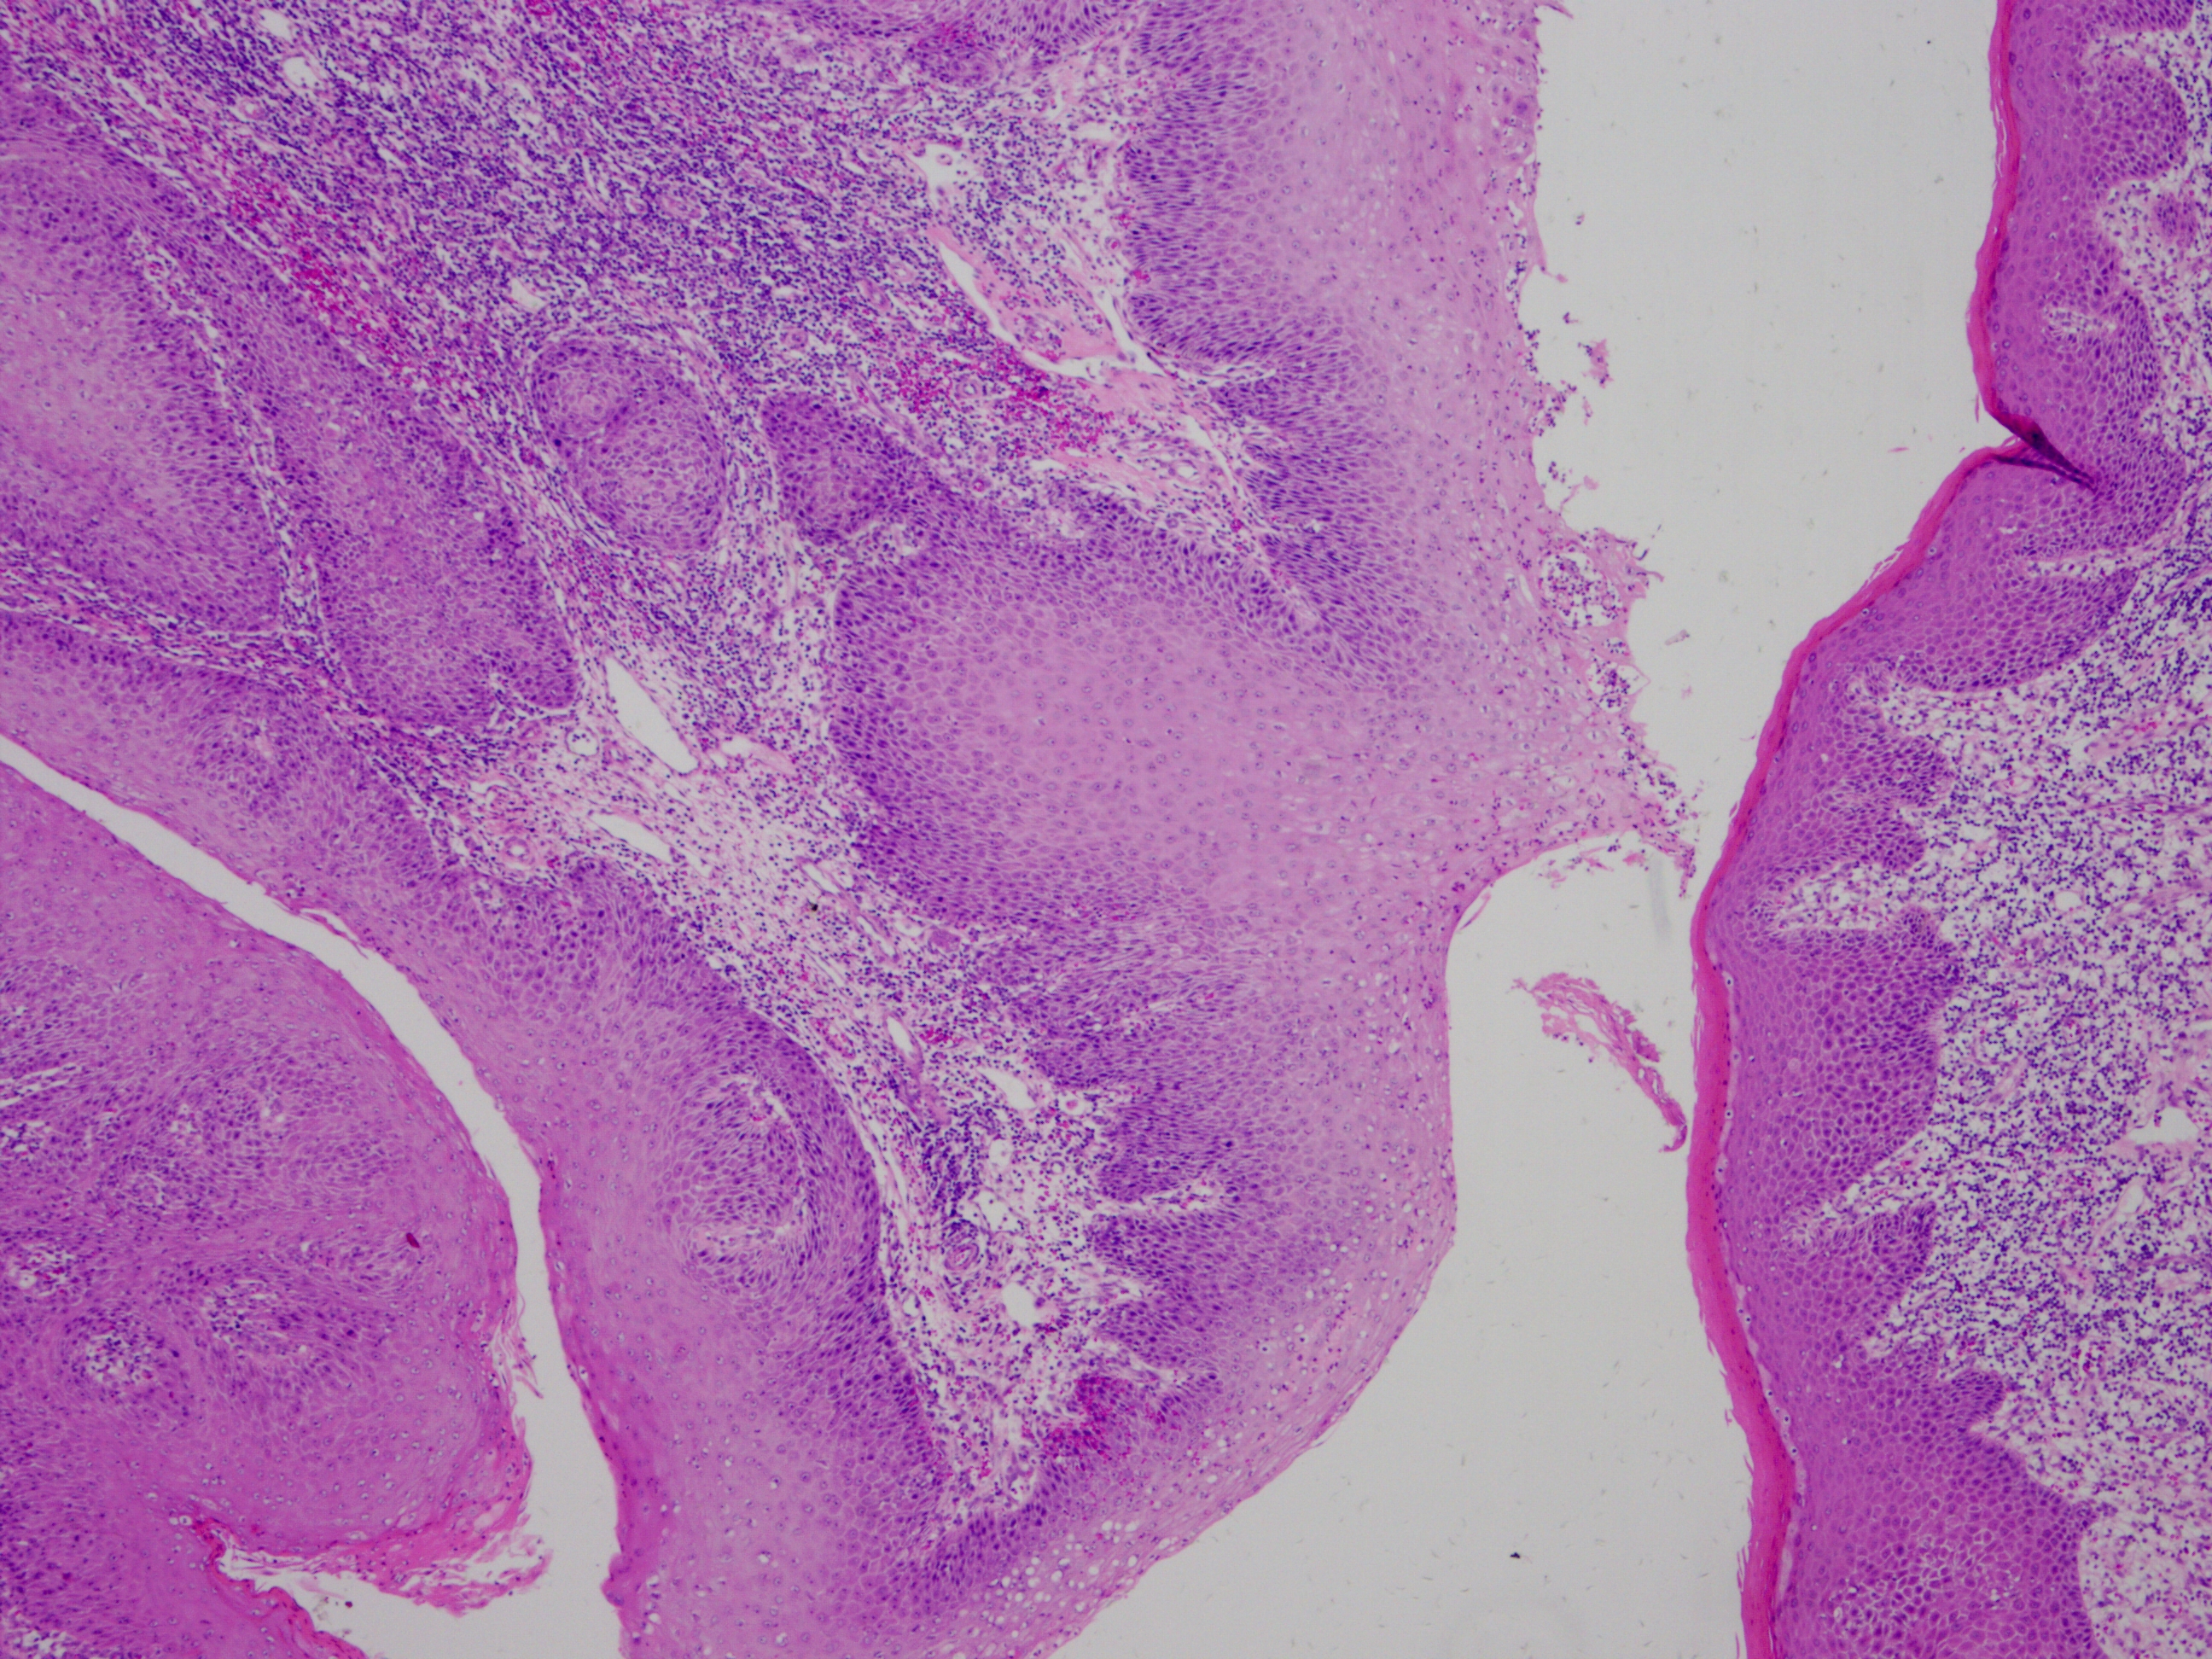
Image 1: H&E stain, original magnification x40.
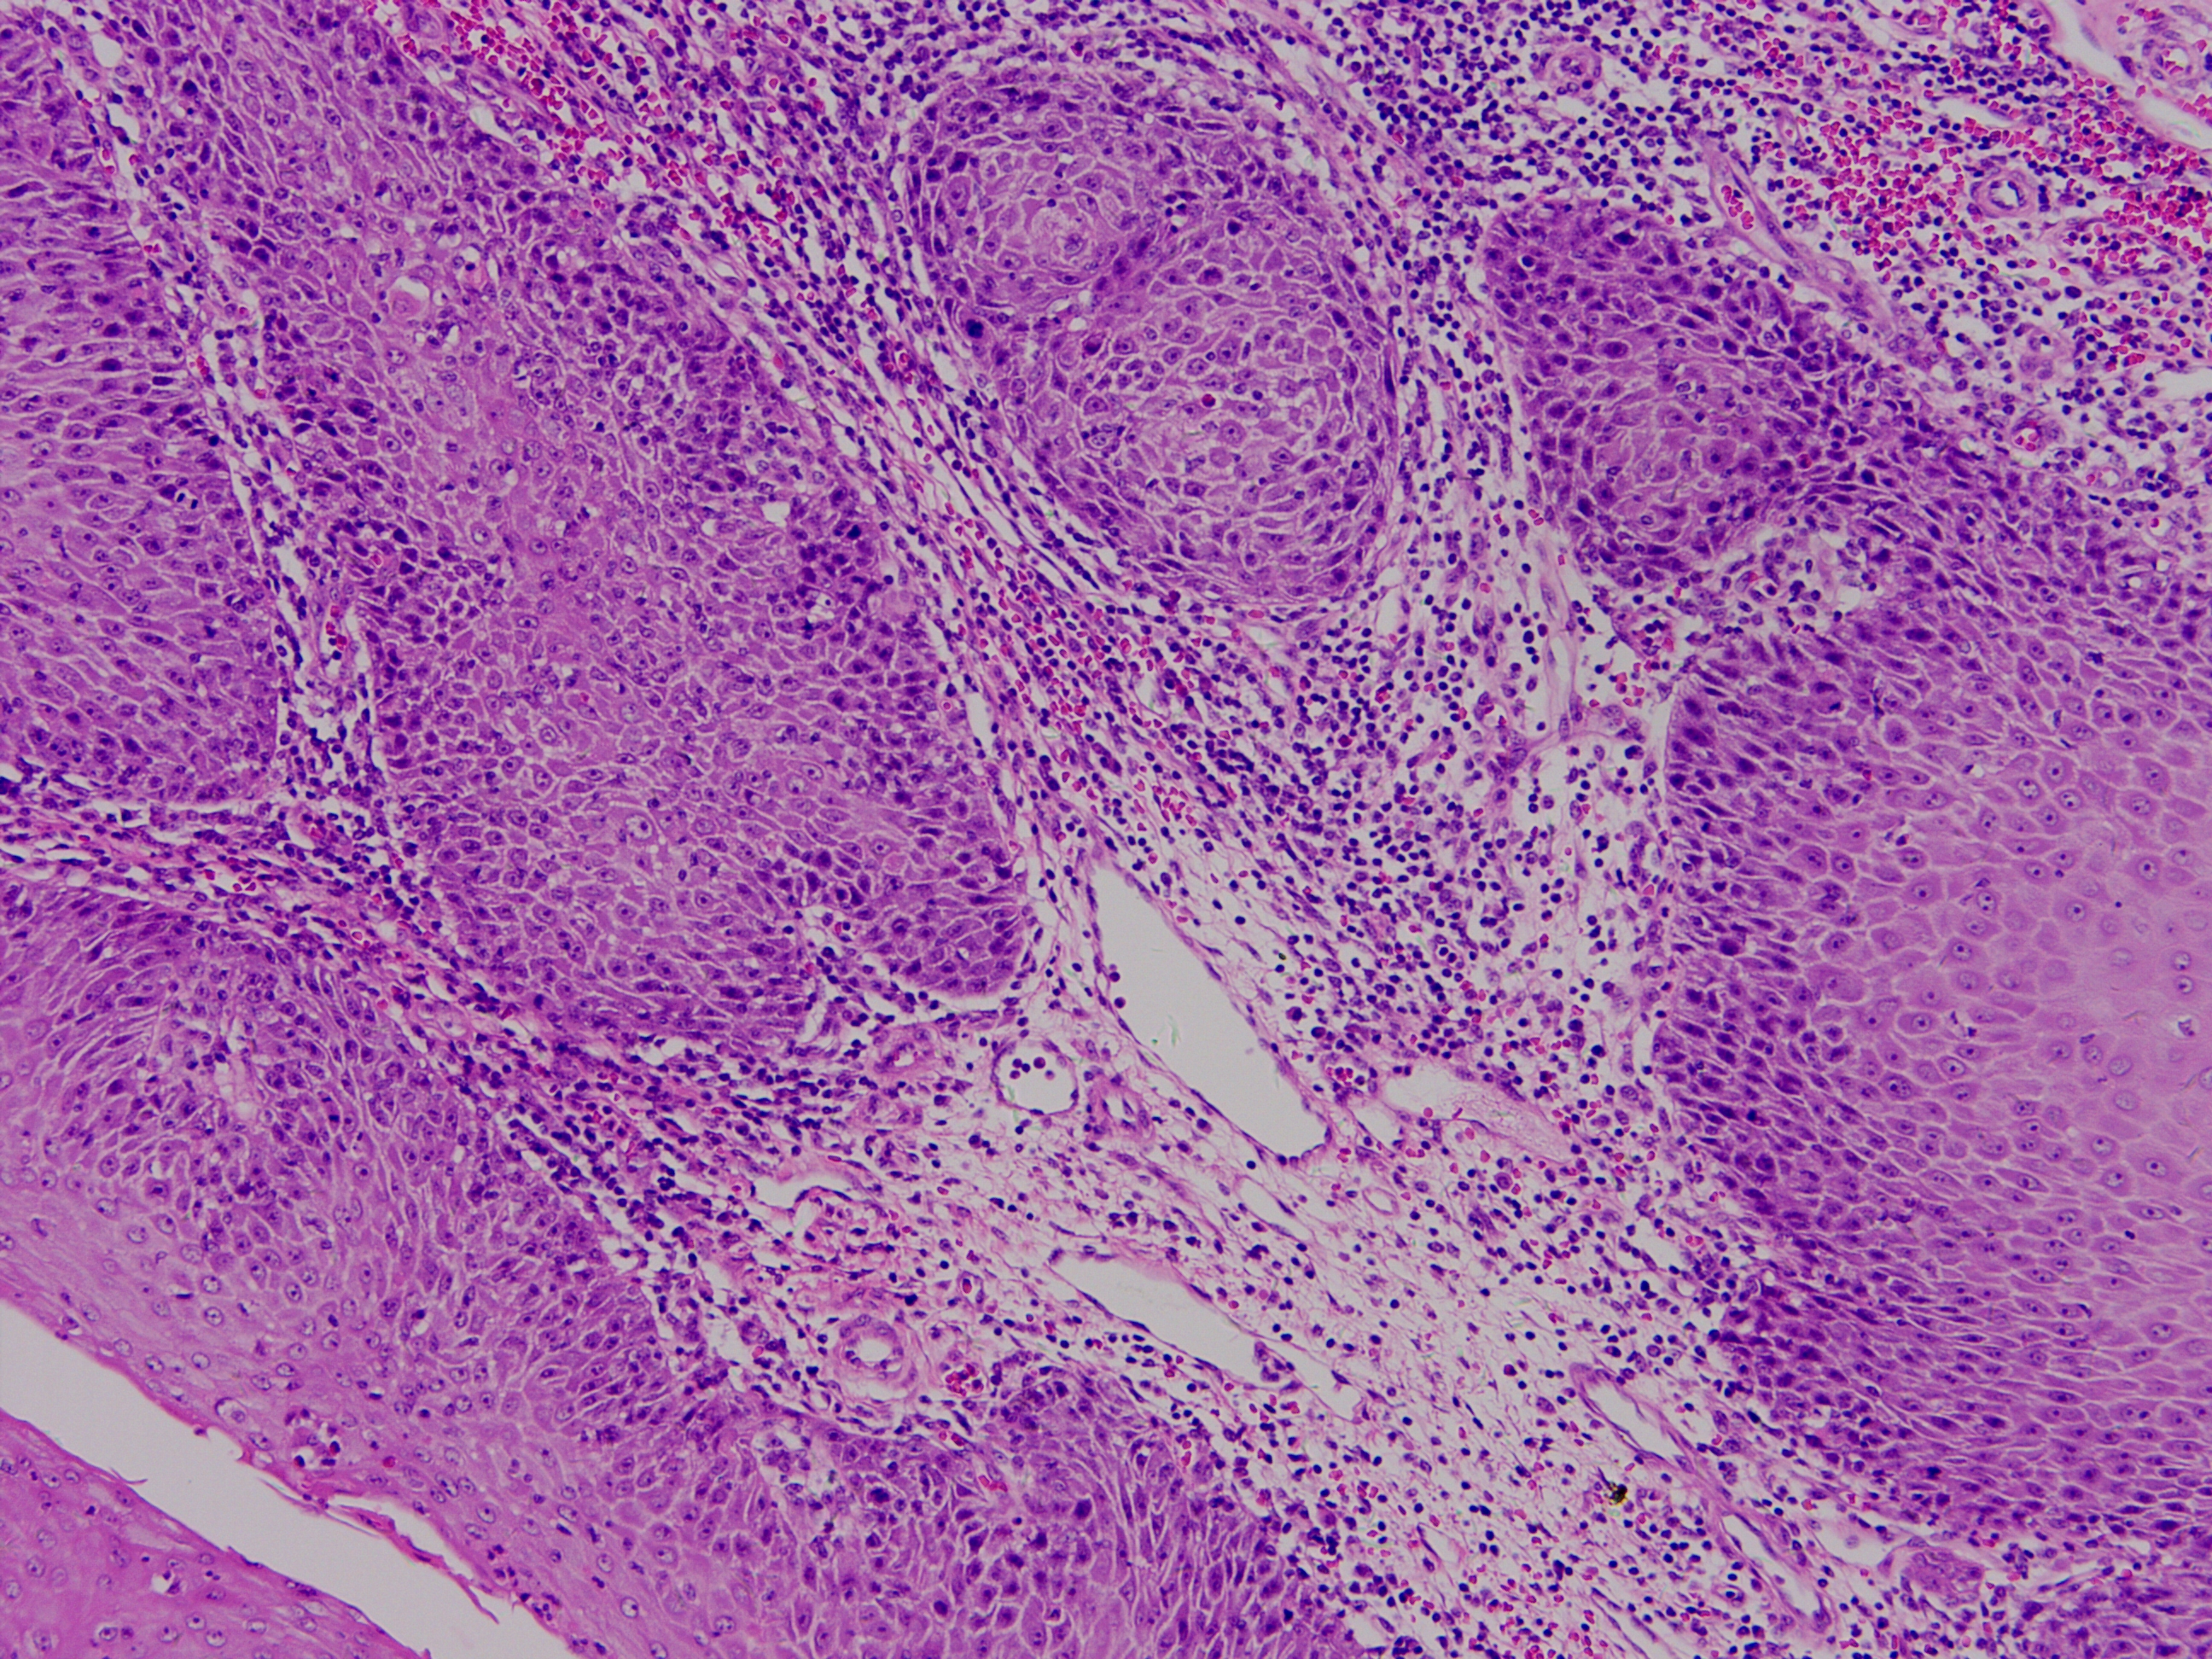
Image 2: H&E stain, original magnification x100.
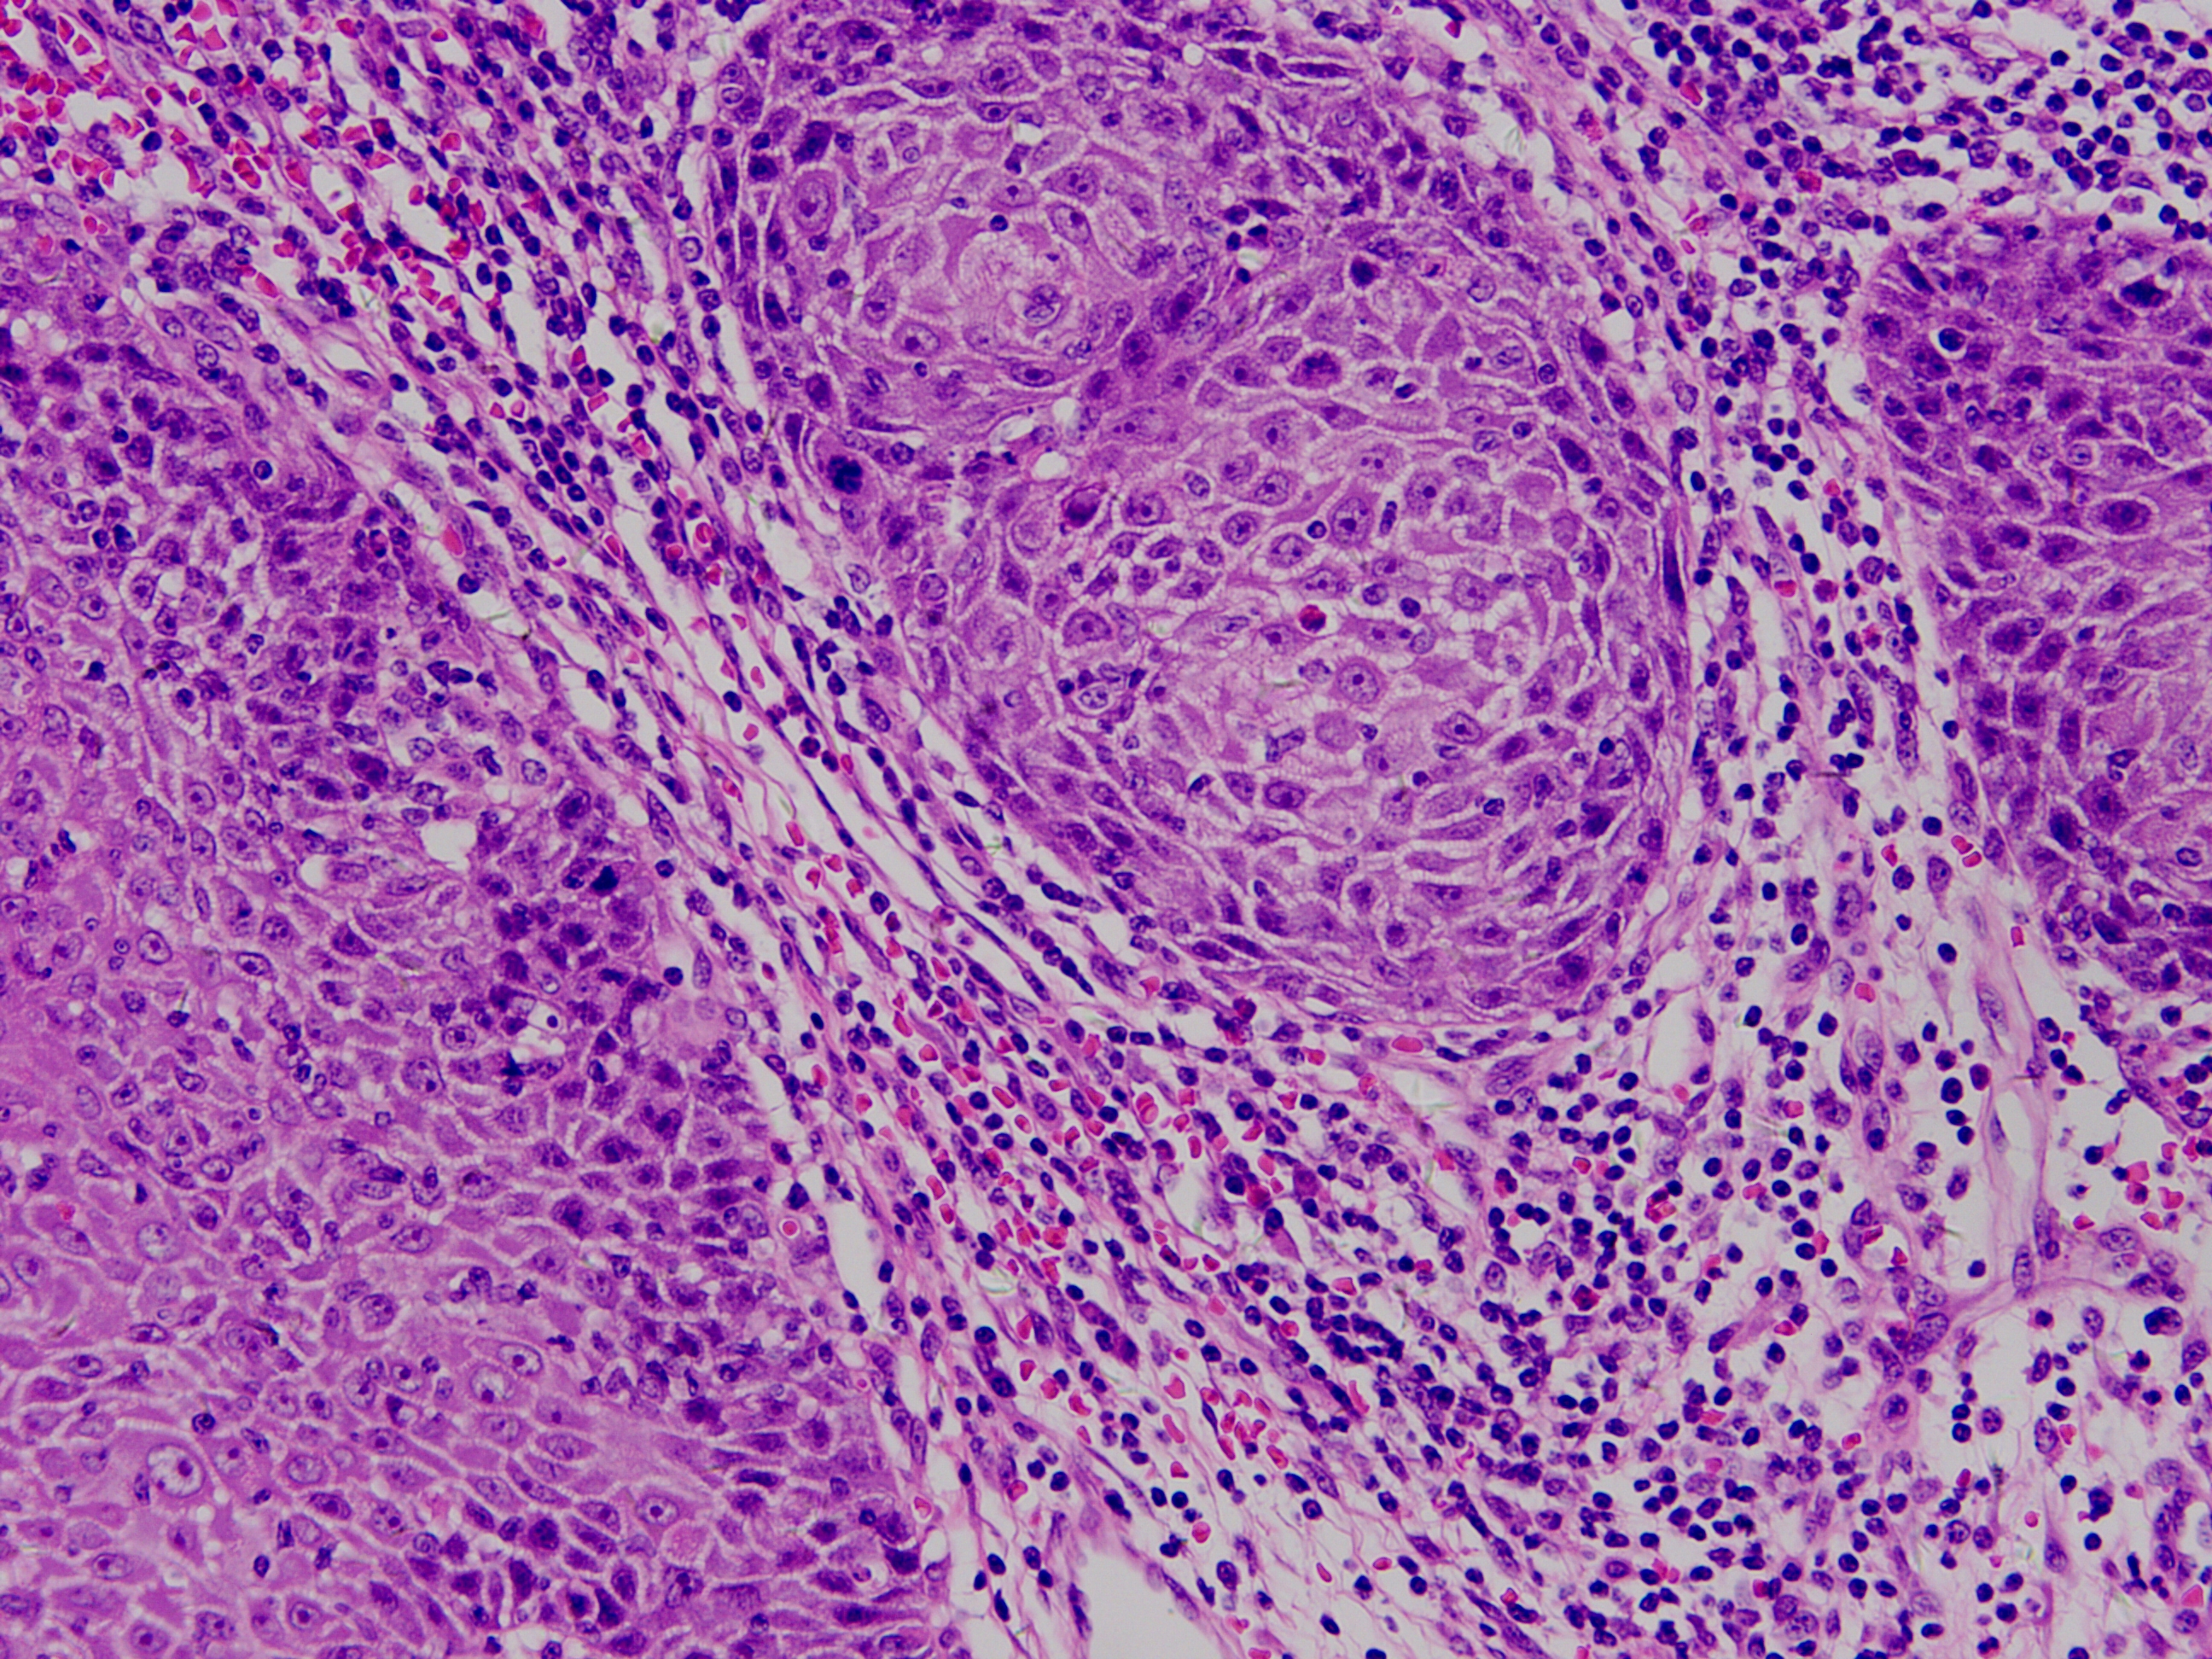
Image 3: H&E stain, original magnification x200.
Light microscopy, hematoxylin and eosin stain, tissue from the inner cheek. In view is the lesion.
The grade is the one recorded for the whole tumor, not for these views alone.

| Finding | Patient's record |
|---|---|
| Diagnosis | oral squamous cell carcinoma |
| Histologic grade | well differentiated |